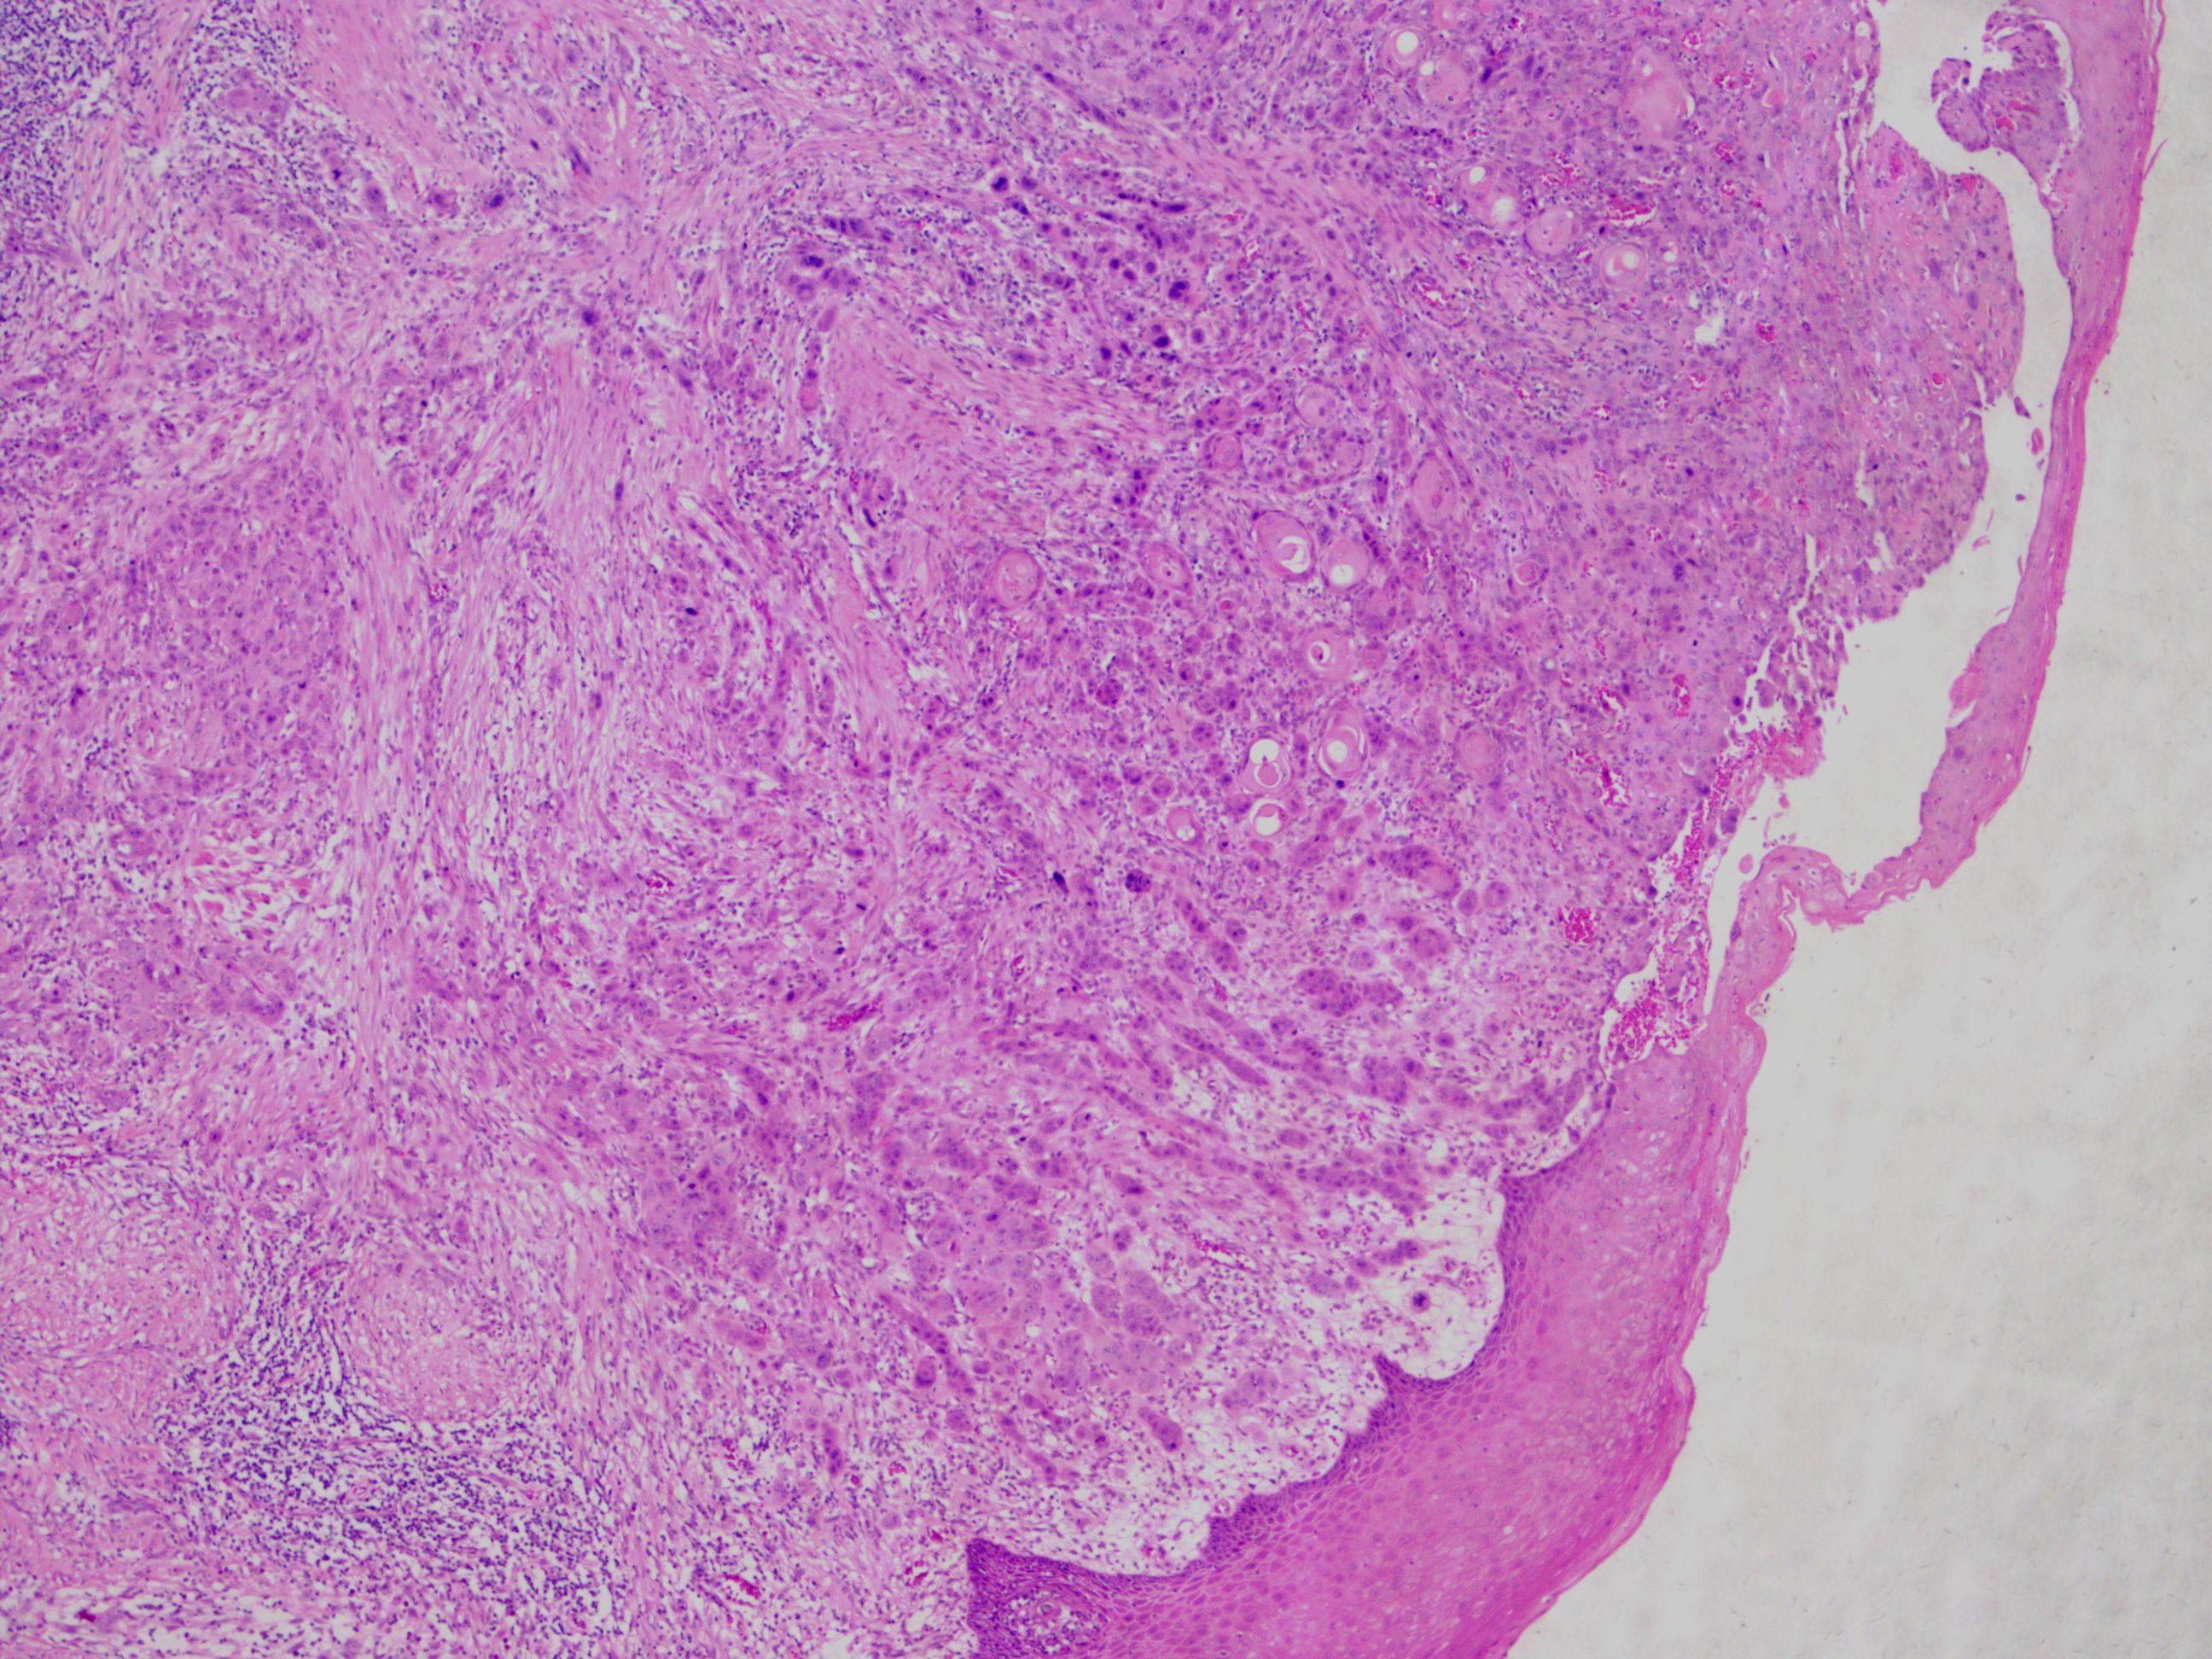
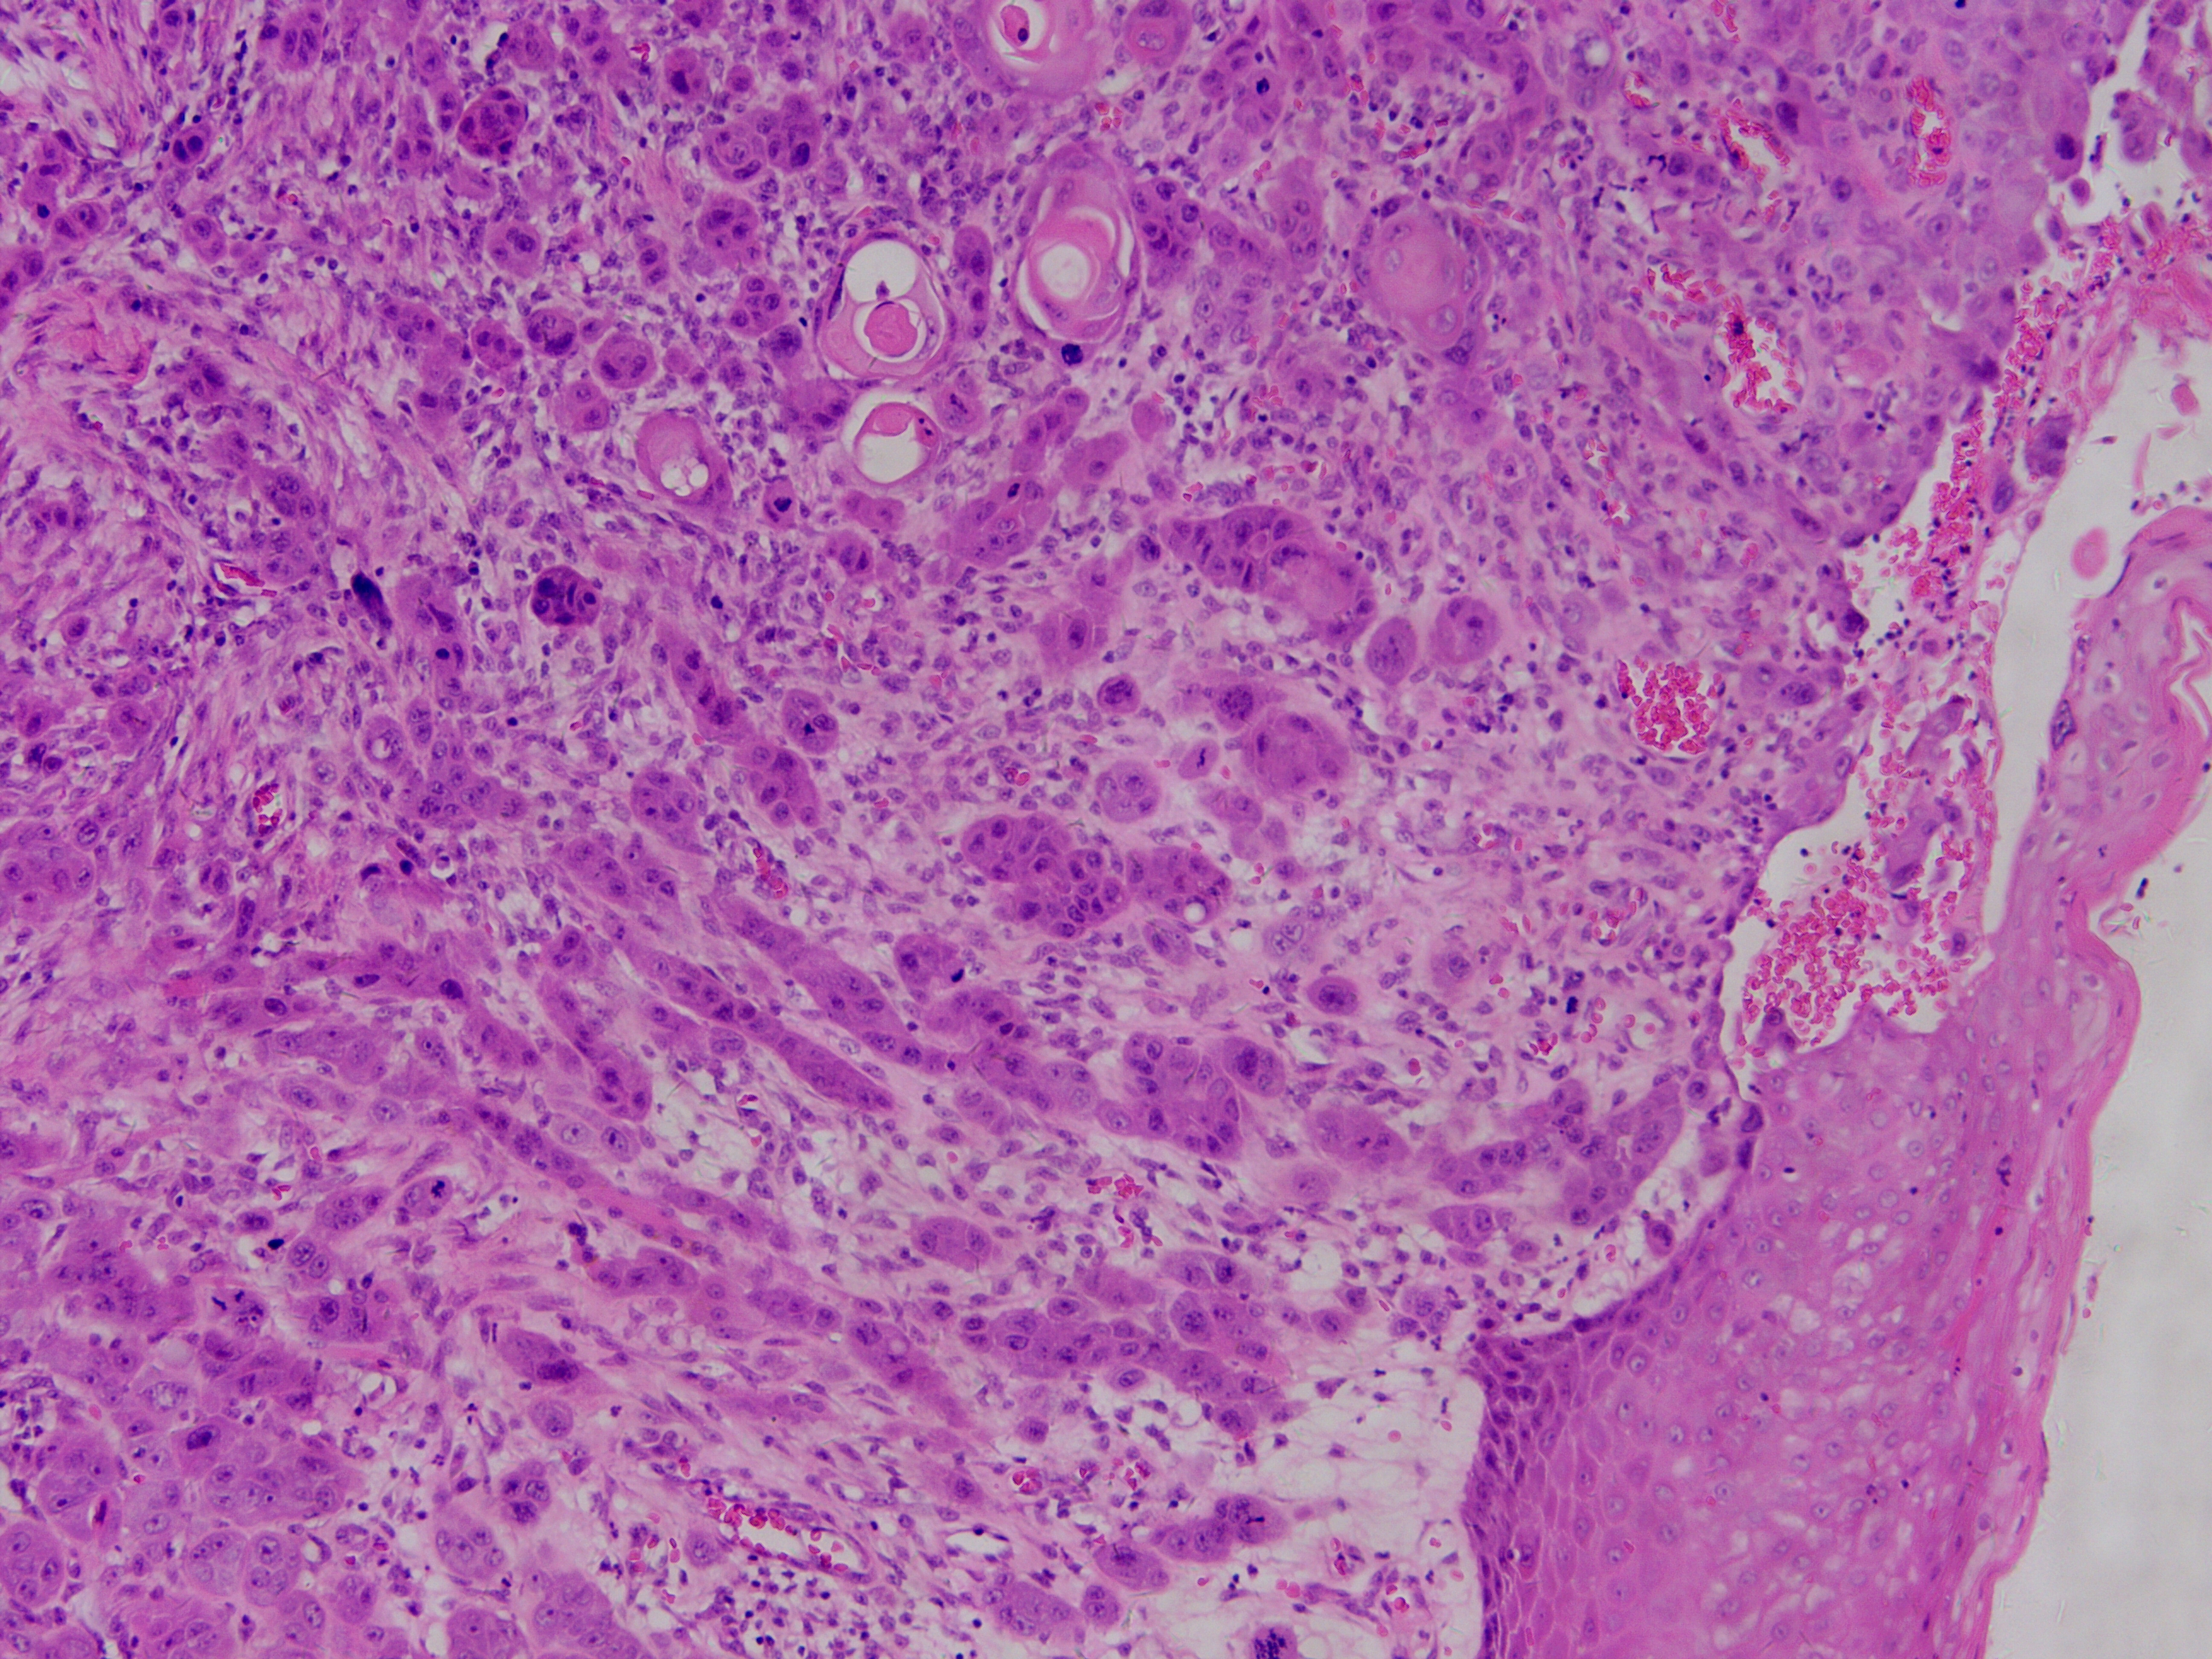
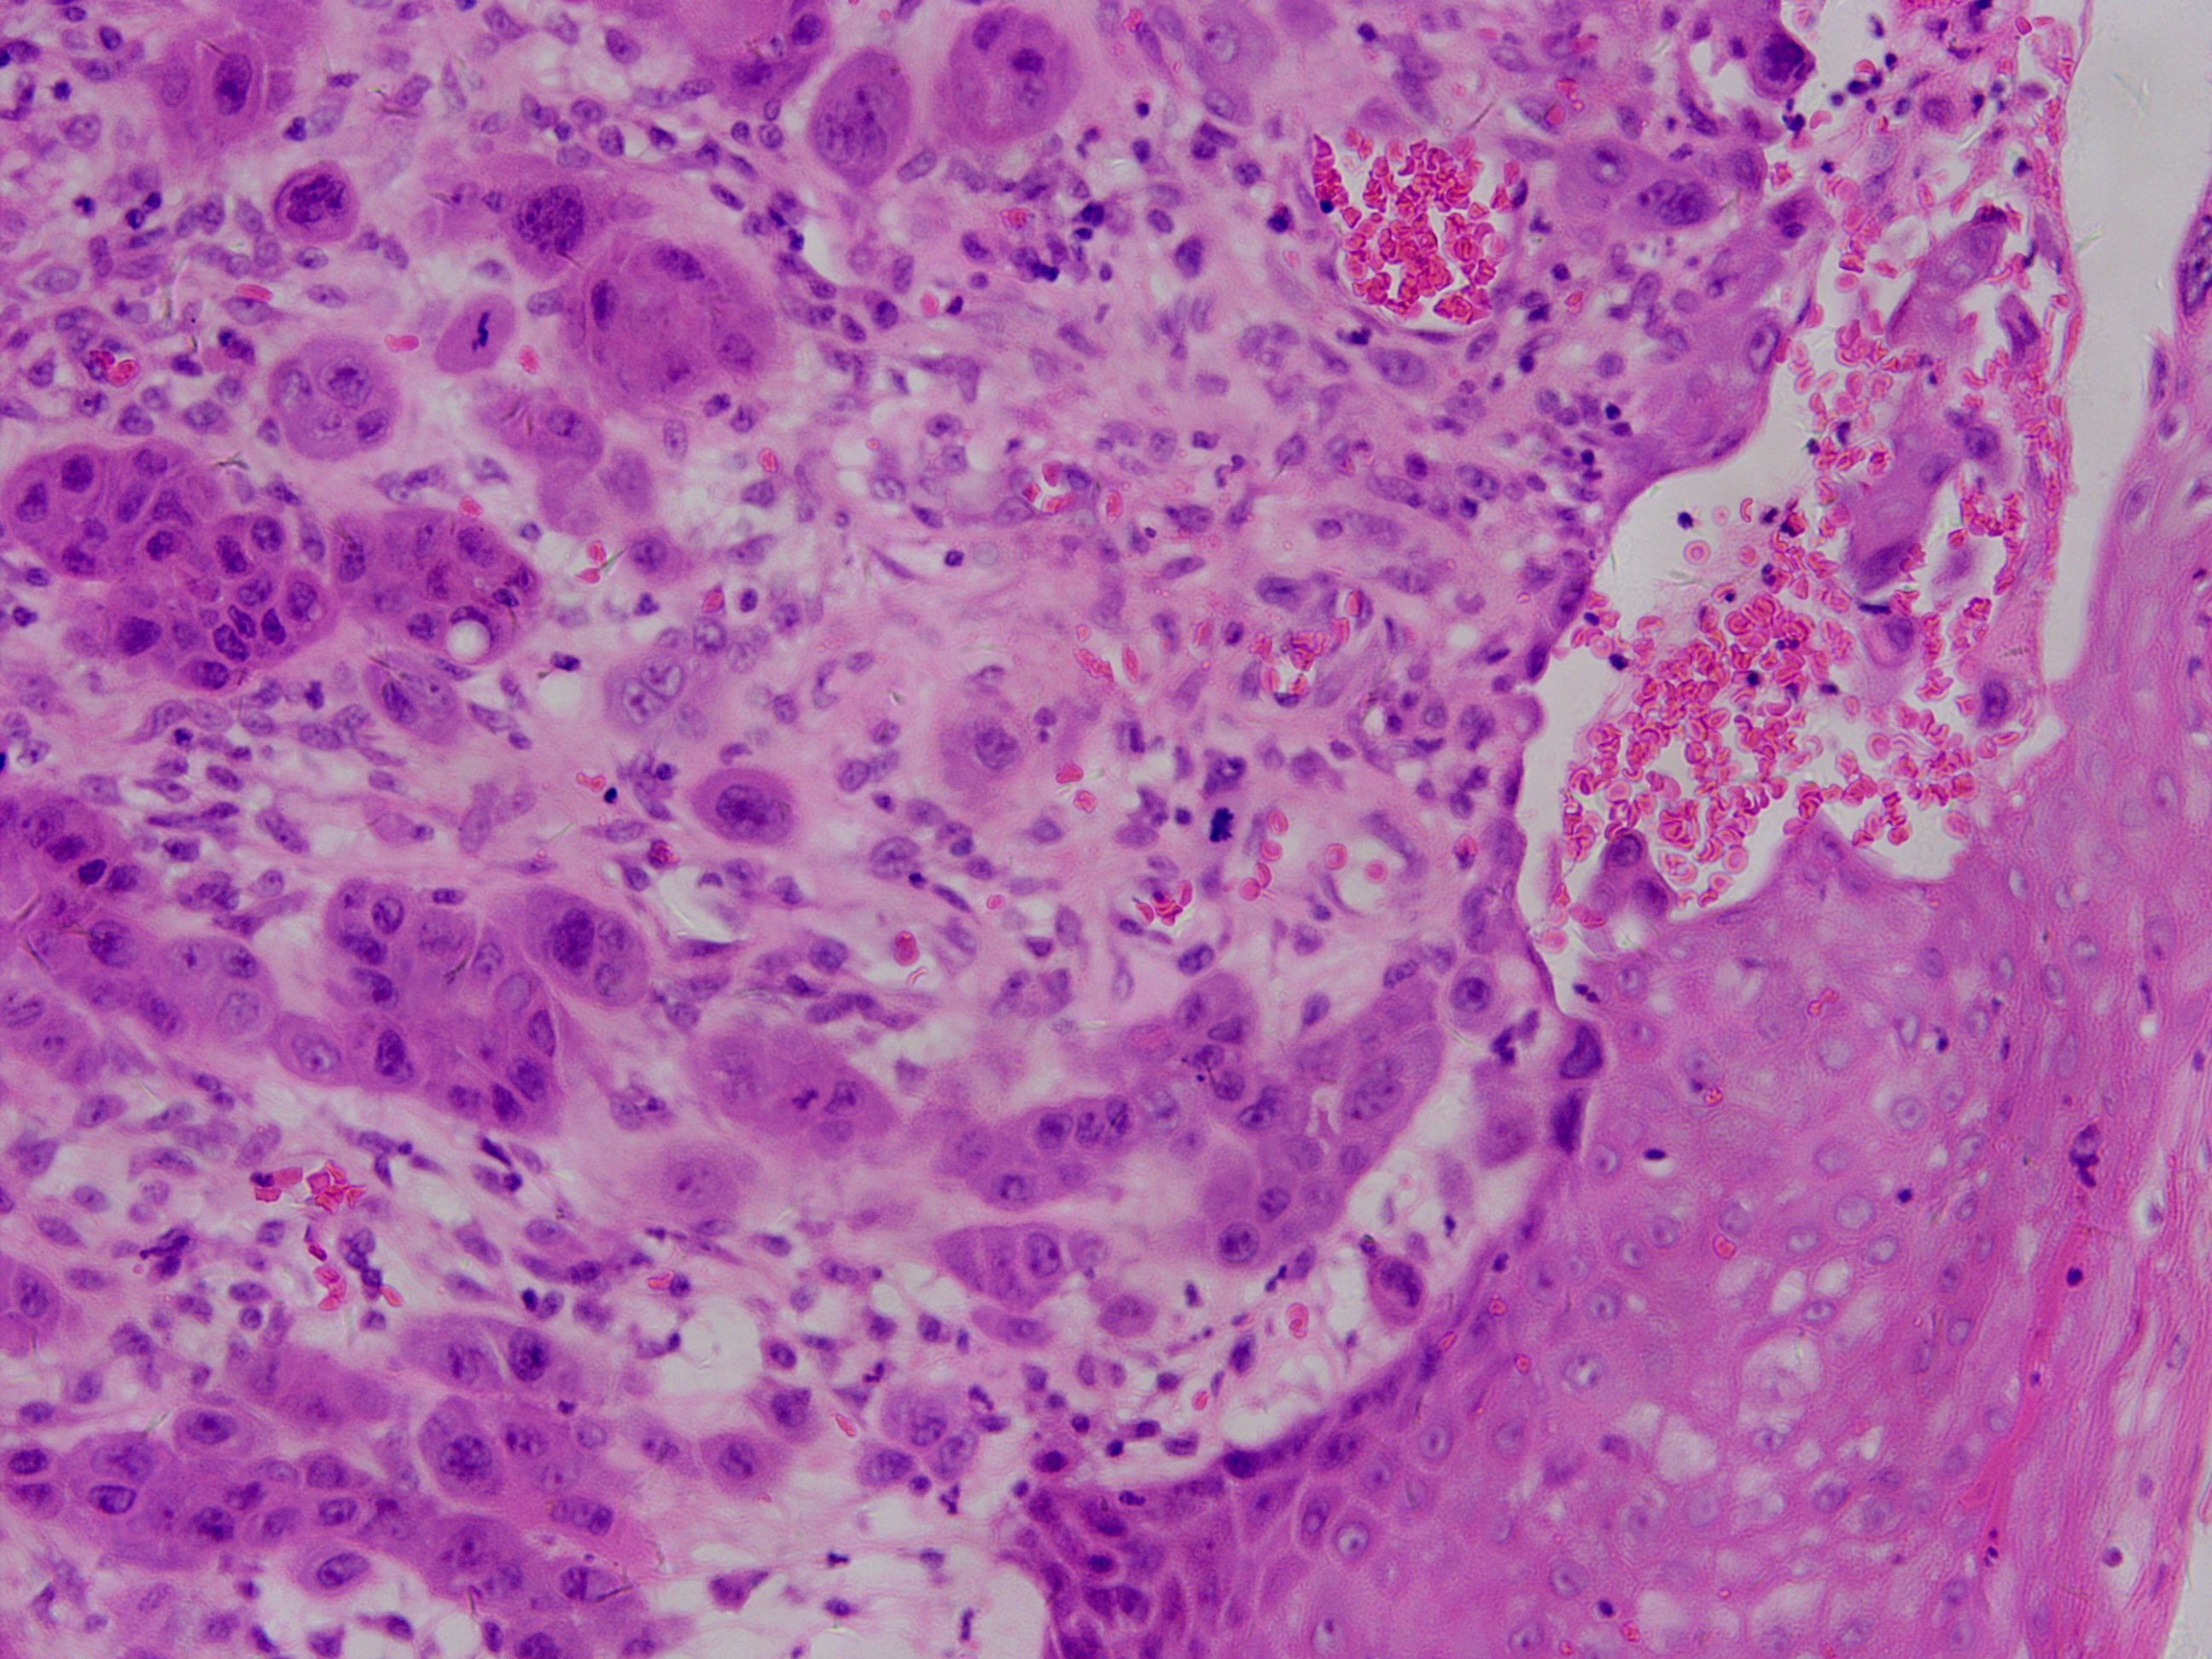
Histology of a lesion of the tongue (H&E). The pathologist photographed the lesion at total magnifications of 40×, 100× and 200×, in that order.
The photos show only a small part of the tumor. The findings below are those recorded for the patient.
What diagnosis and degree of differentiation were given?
Squamous cell carcinoma (SCC), moderately differentiated.
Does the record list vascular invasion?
No, none was recorded.
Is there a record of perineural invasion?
No, none was recorded.
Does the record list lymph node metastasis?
No.
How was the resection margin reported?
Negative.